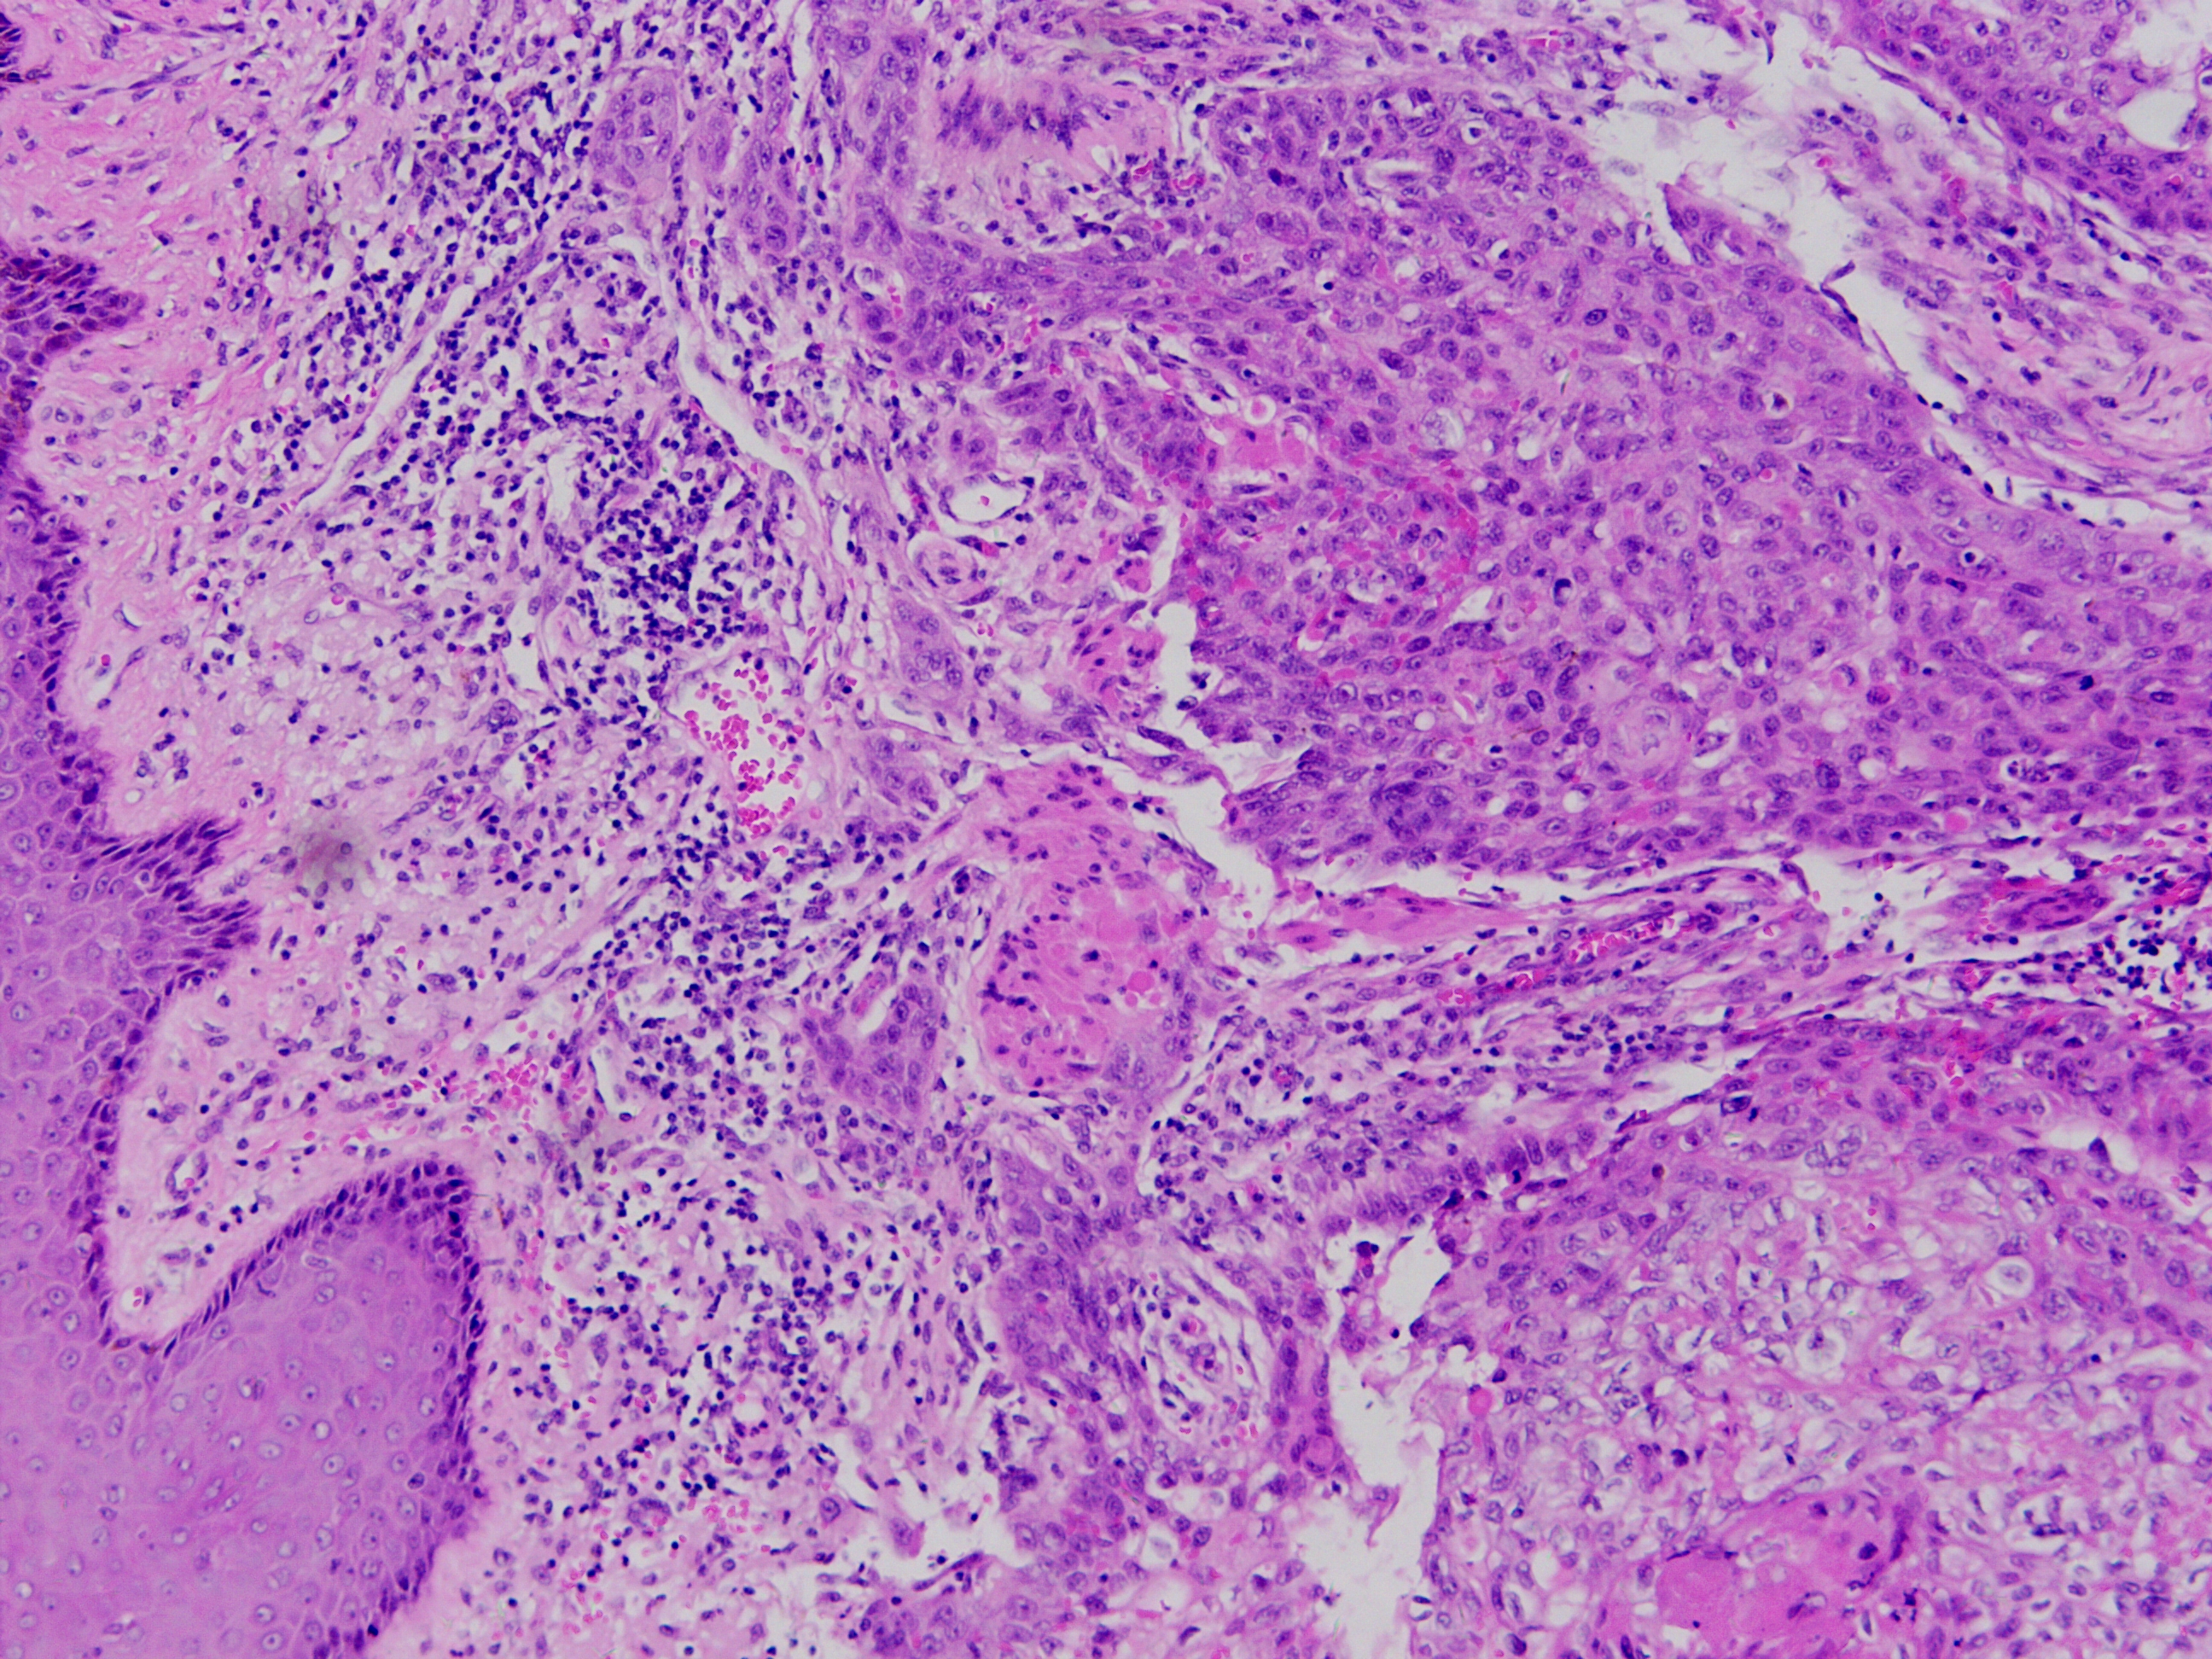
Above: original magnification ×100.
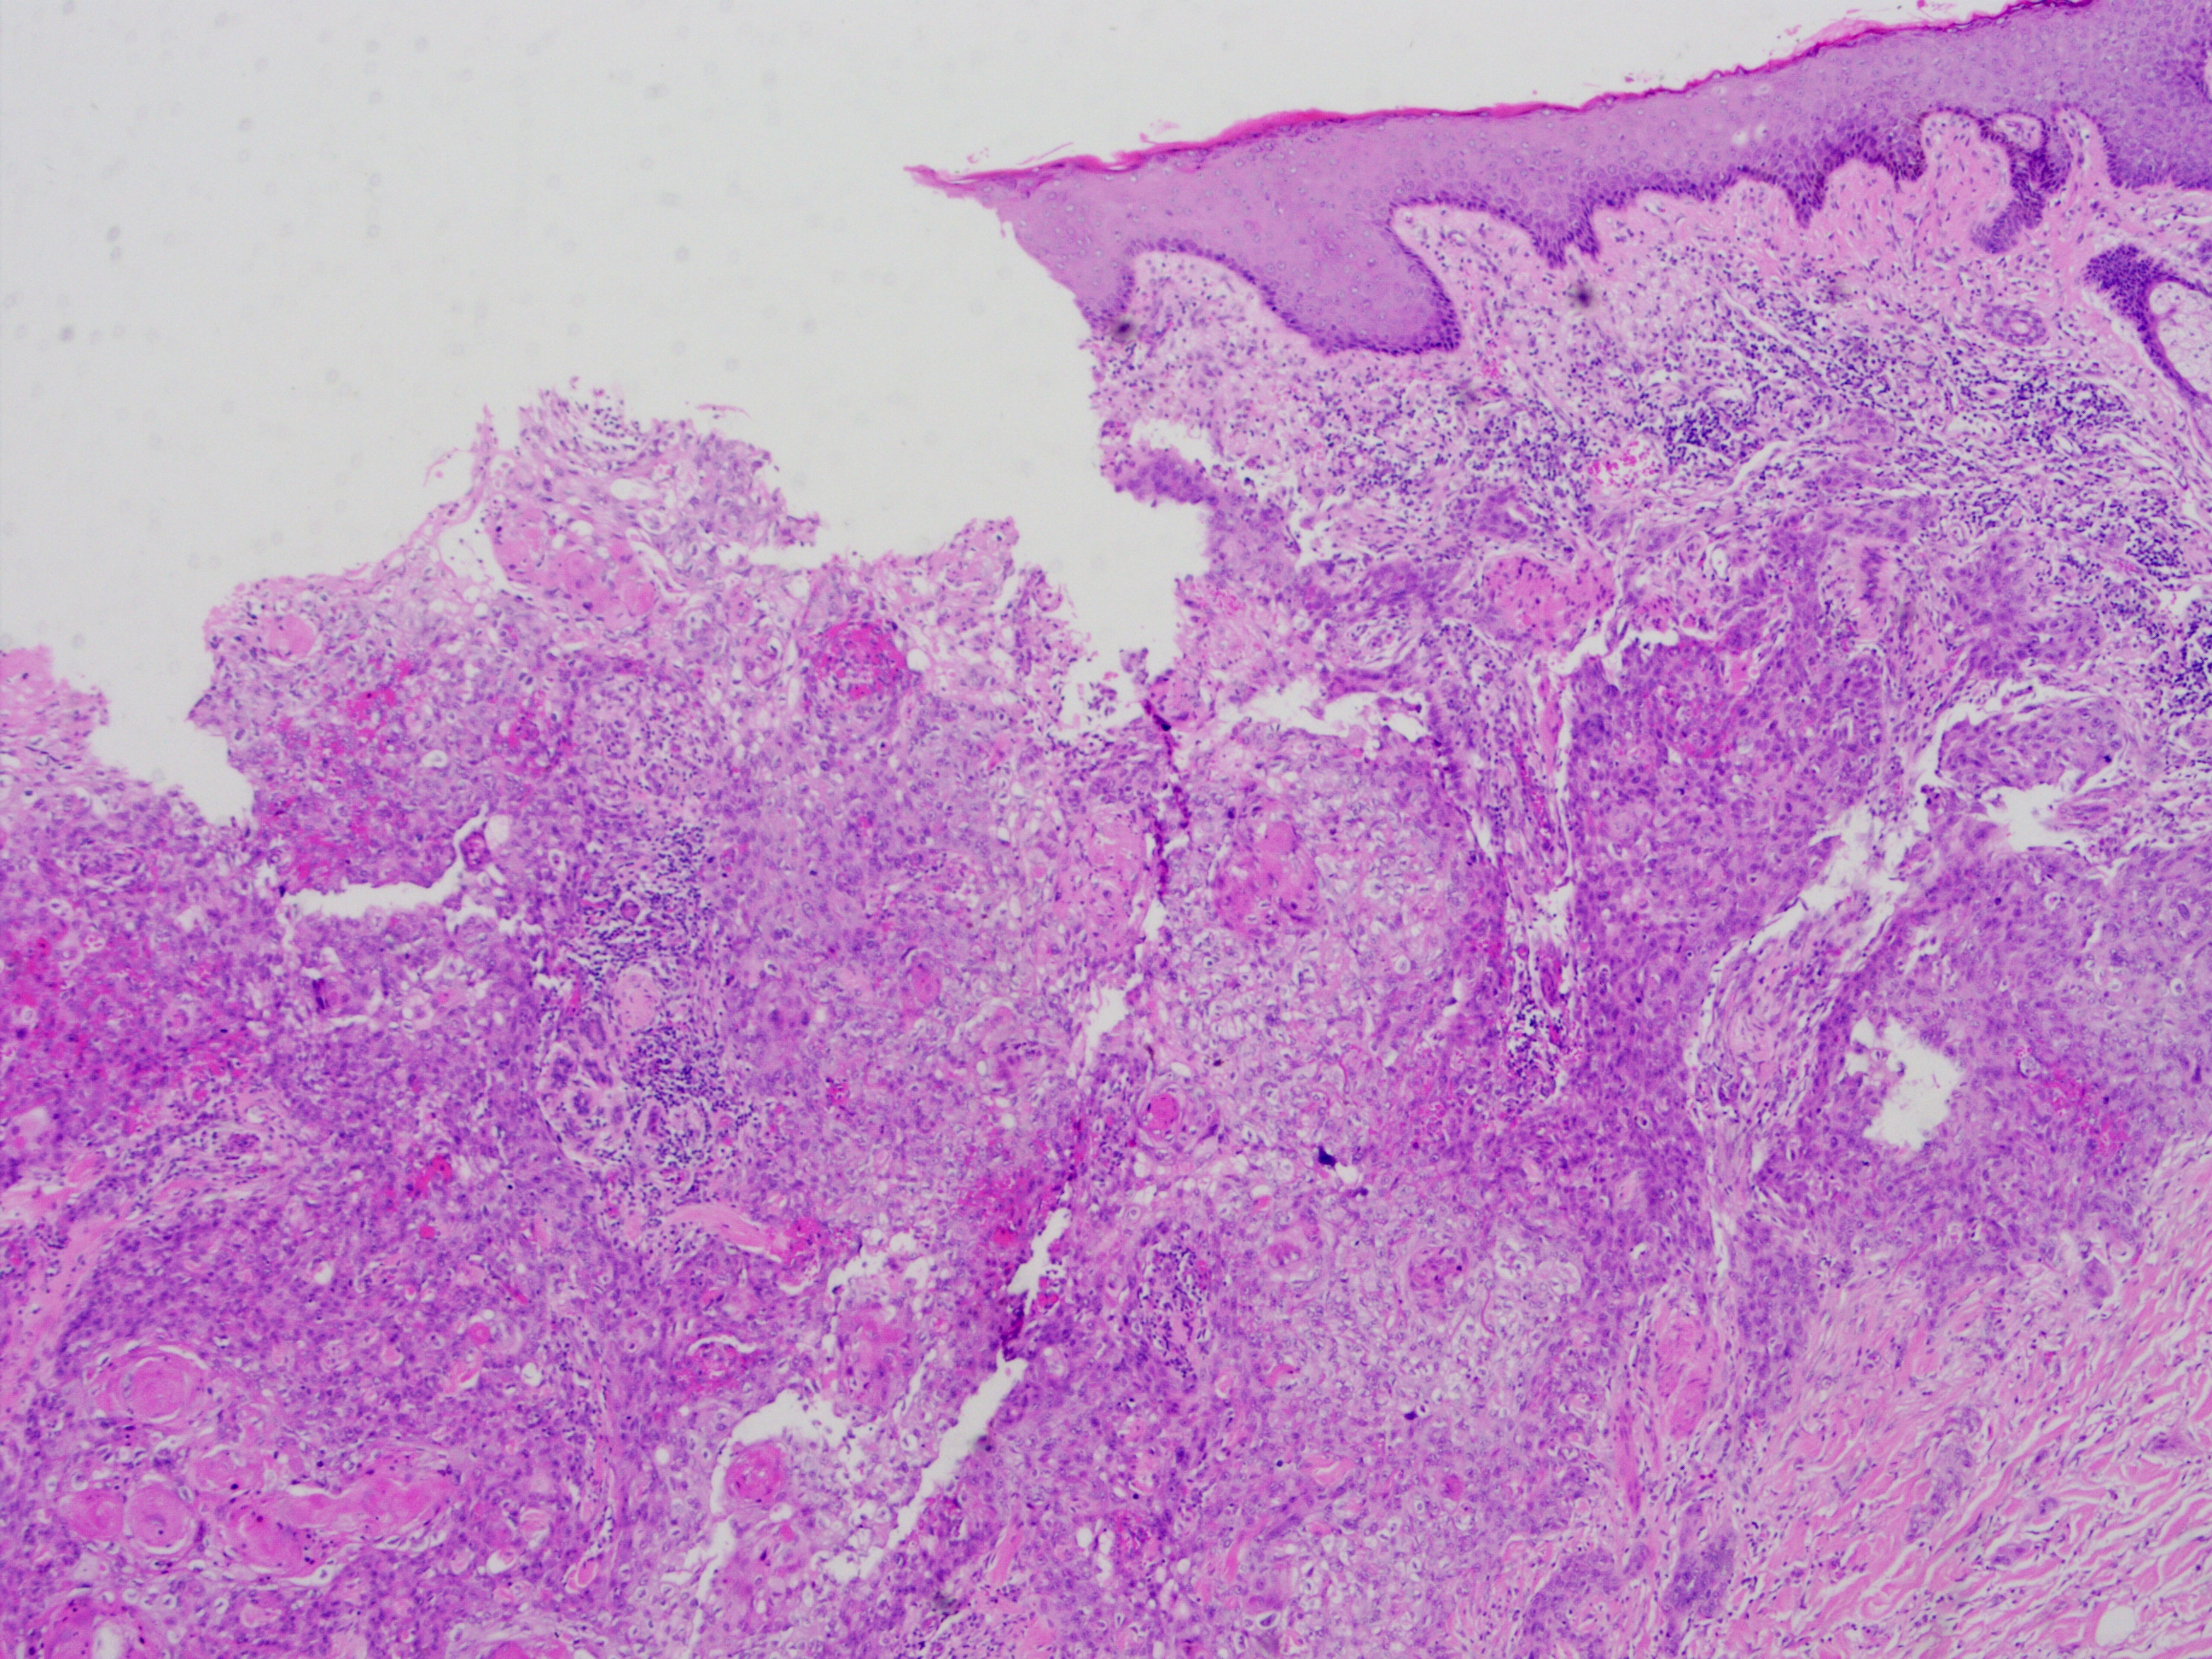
Above: original magnification ×40.
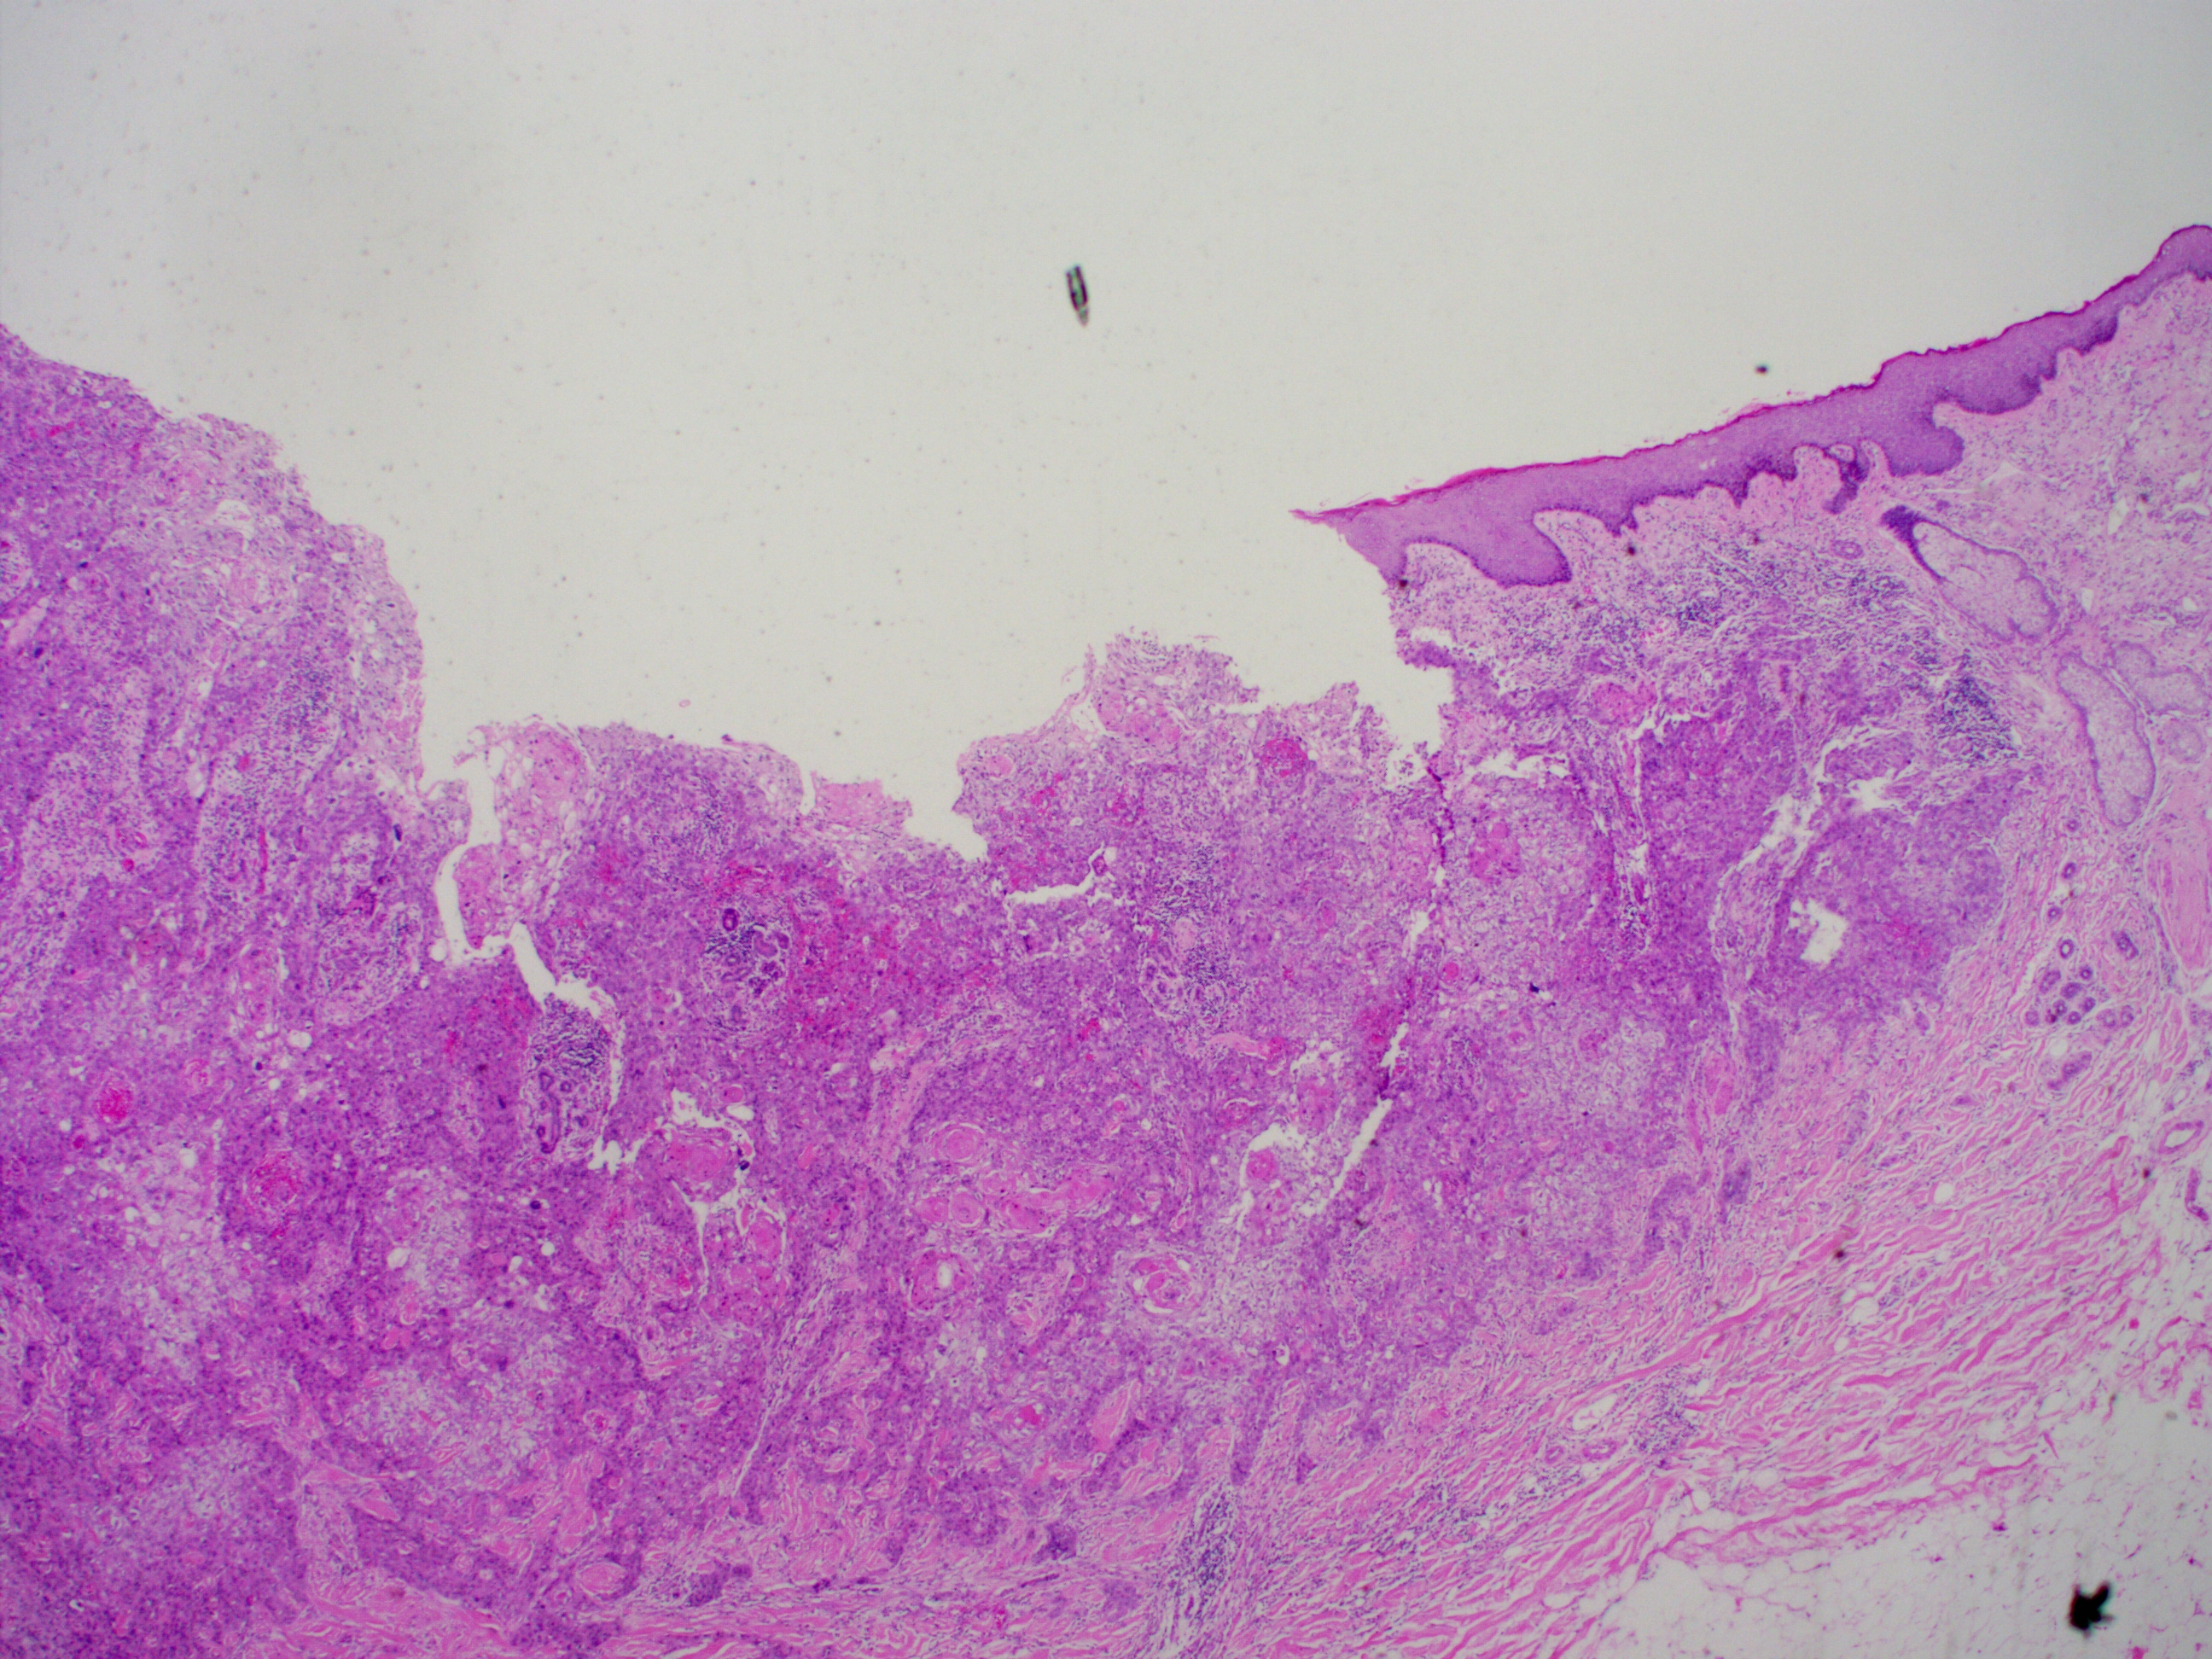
Above: original magnification ×20.
Hematoxylin and eosin section from the gingiva or jaw, with the tumor photographed through the microscope.
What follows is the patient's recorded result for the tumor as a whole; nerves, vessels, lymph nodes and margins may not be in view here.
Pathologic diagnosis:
Moderately differentiated squamous cell carcinoma of the gingiva or jaw.
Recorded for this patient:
The record notes perineural invasion (PNI). There is no record of vascular invasion or lymph node metastasis. The record gives the resection margin as negative.